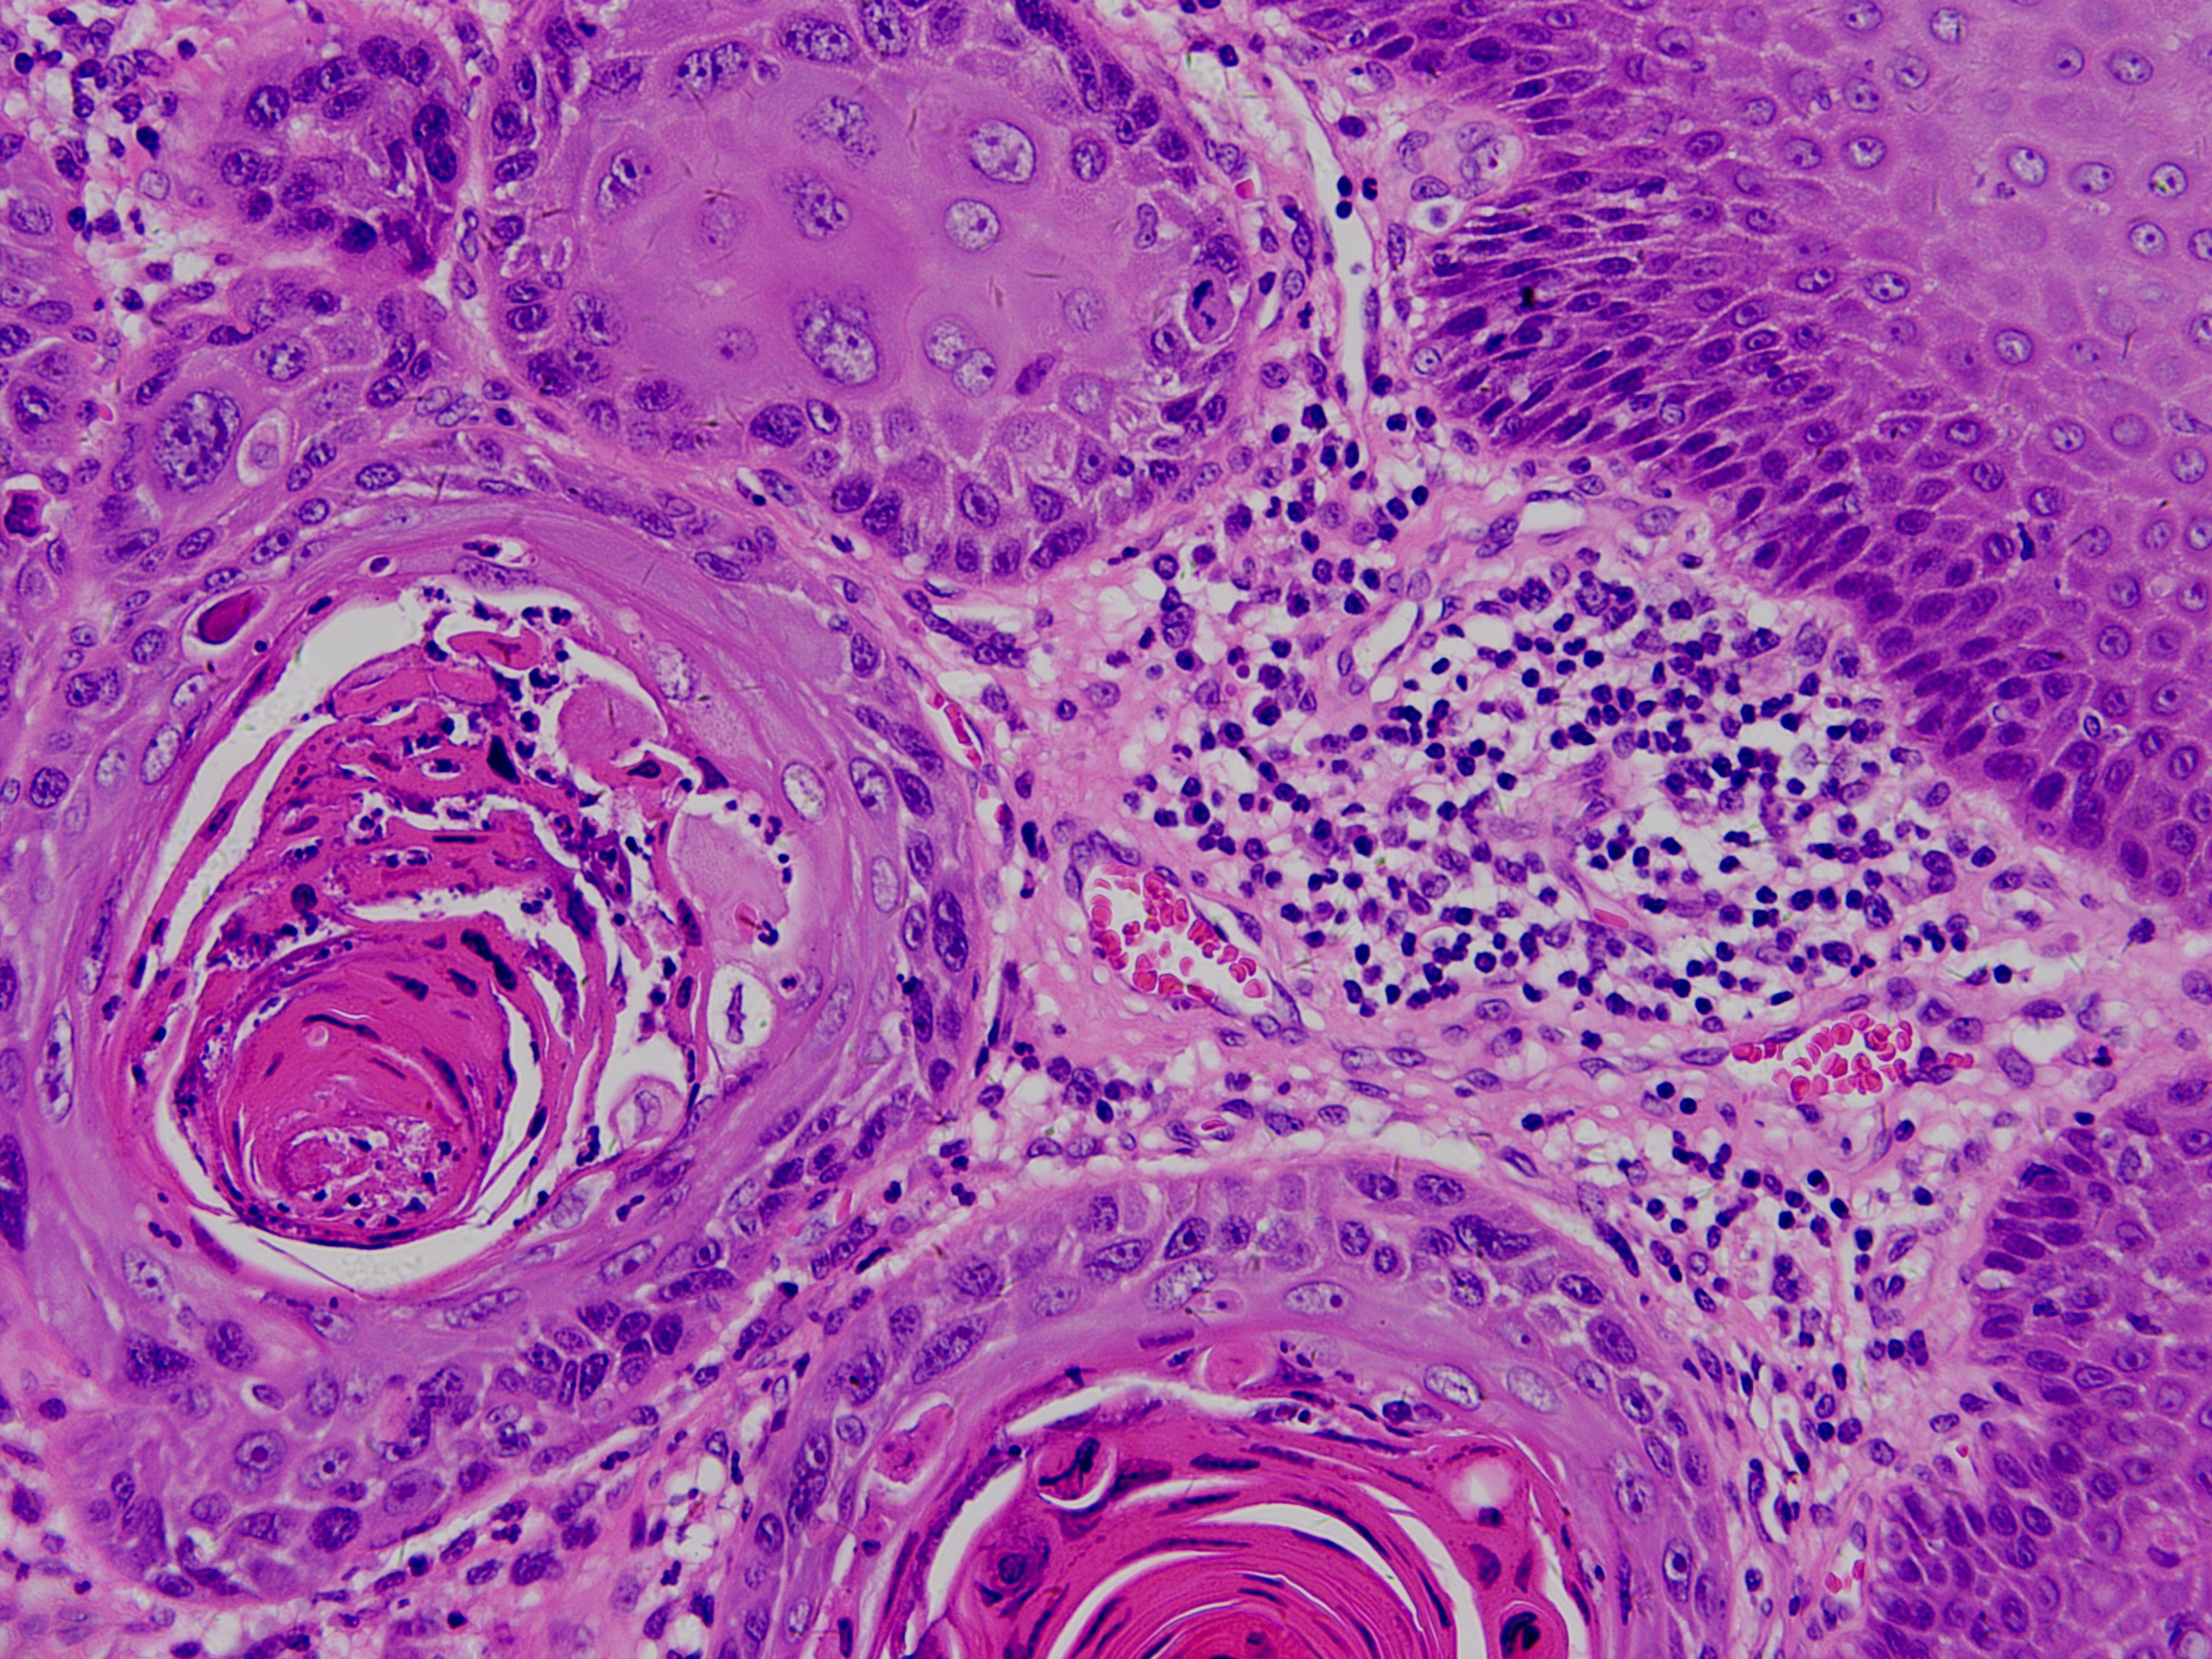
Above: 20× objective.
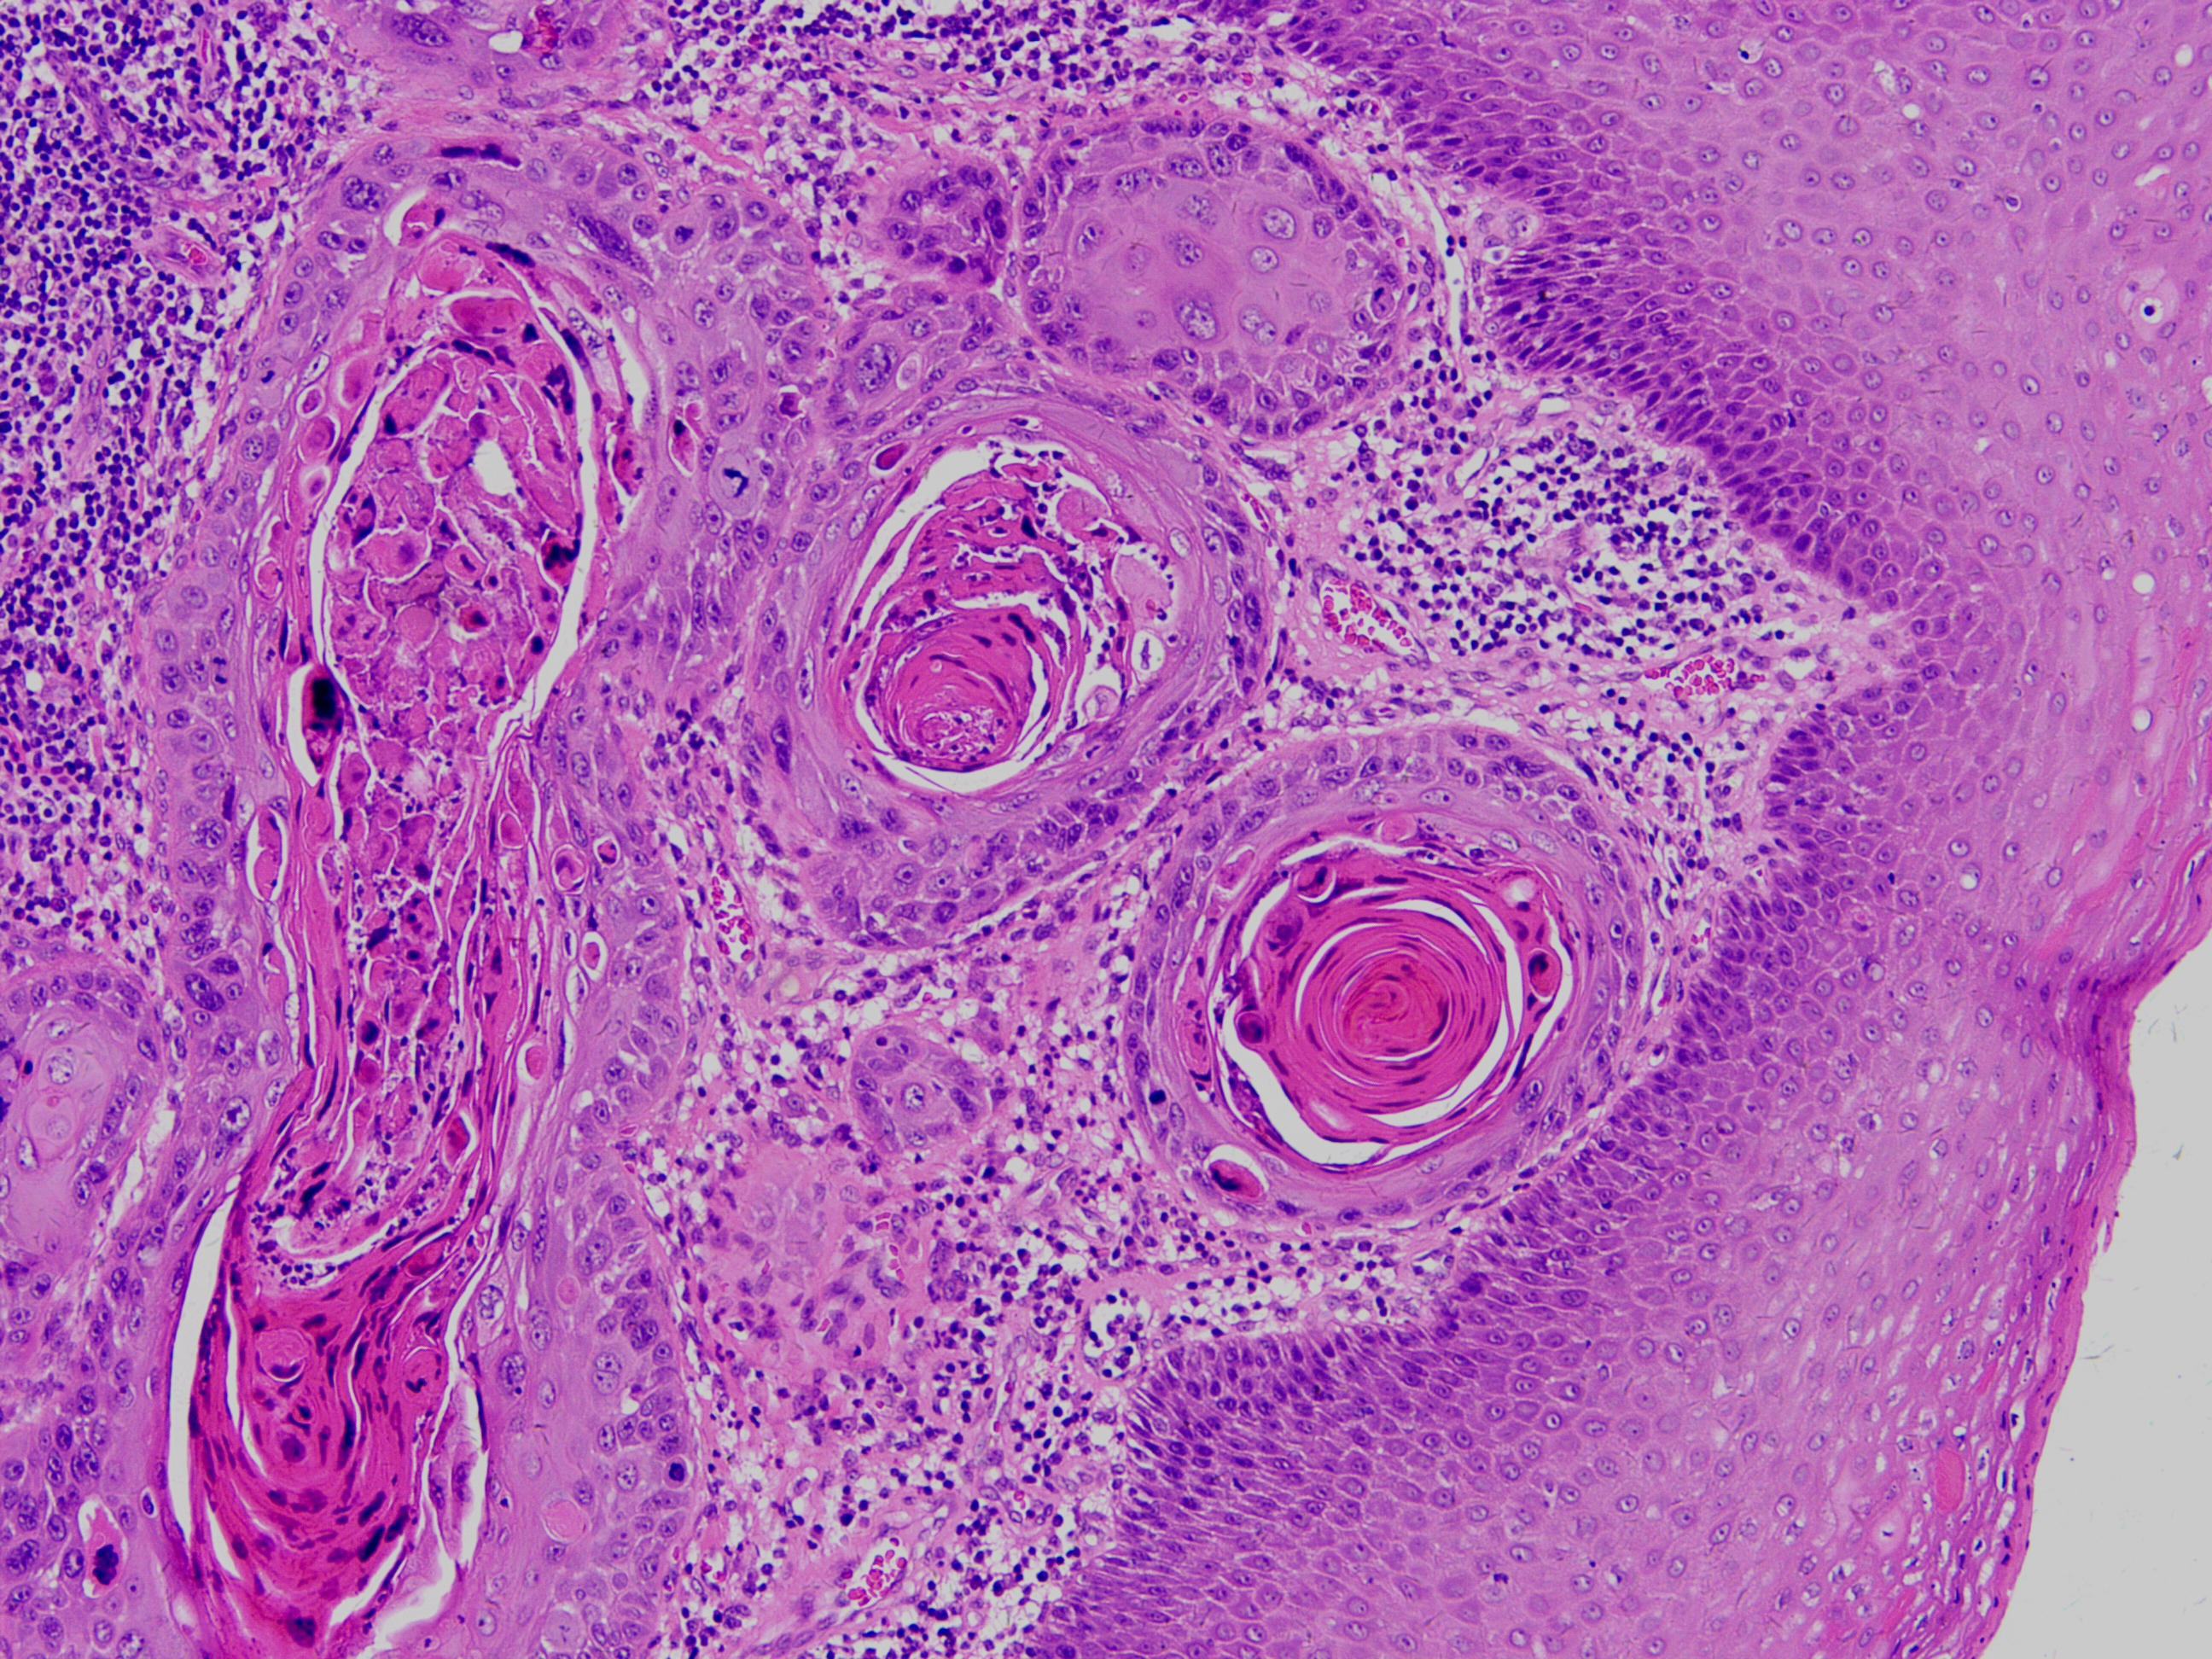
Above: 10× objective.
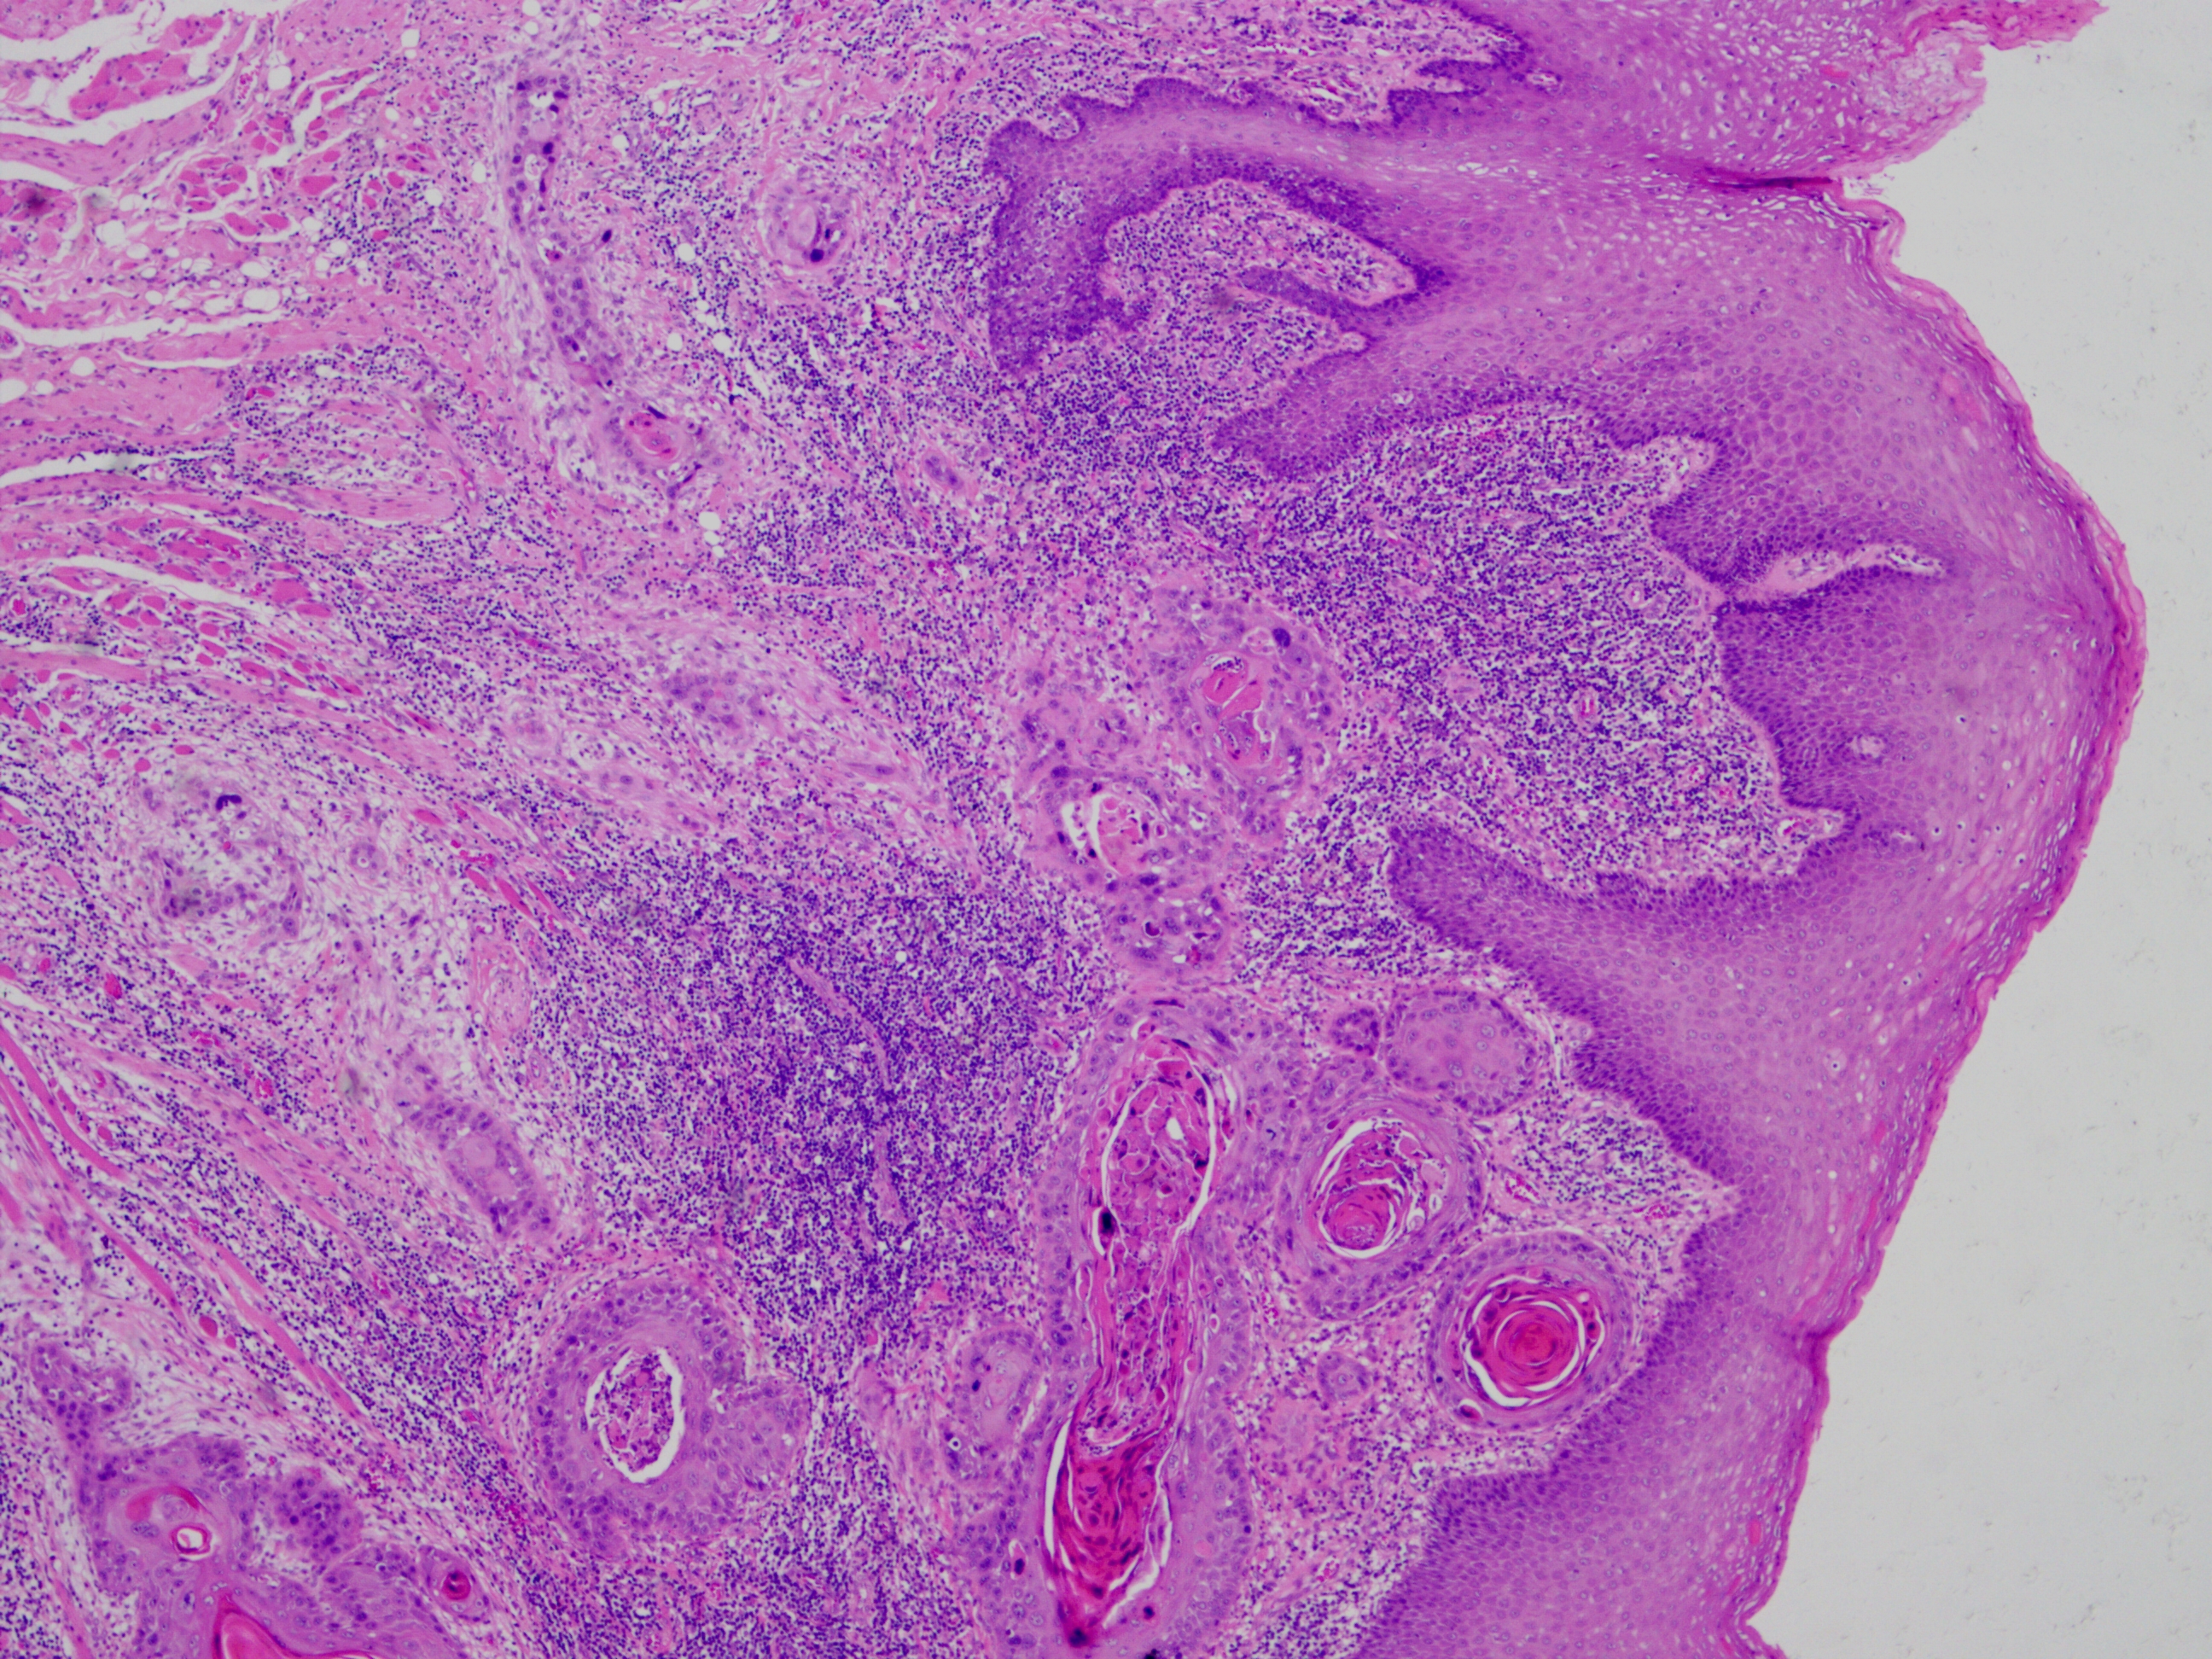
Above: 4× objective.
Formalin-fixed, paraffin-embedded tissue from the tongue, stained with H&E; three microscope photos from the tumor.
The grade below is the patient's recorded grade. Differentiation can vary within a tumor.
The patient's tumor was reported as moderately differentiated oral squamous cell carcinoma.